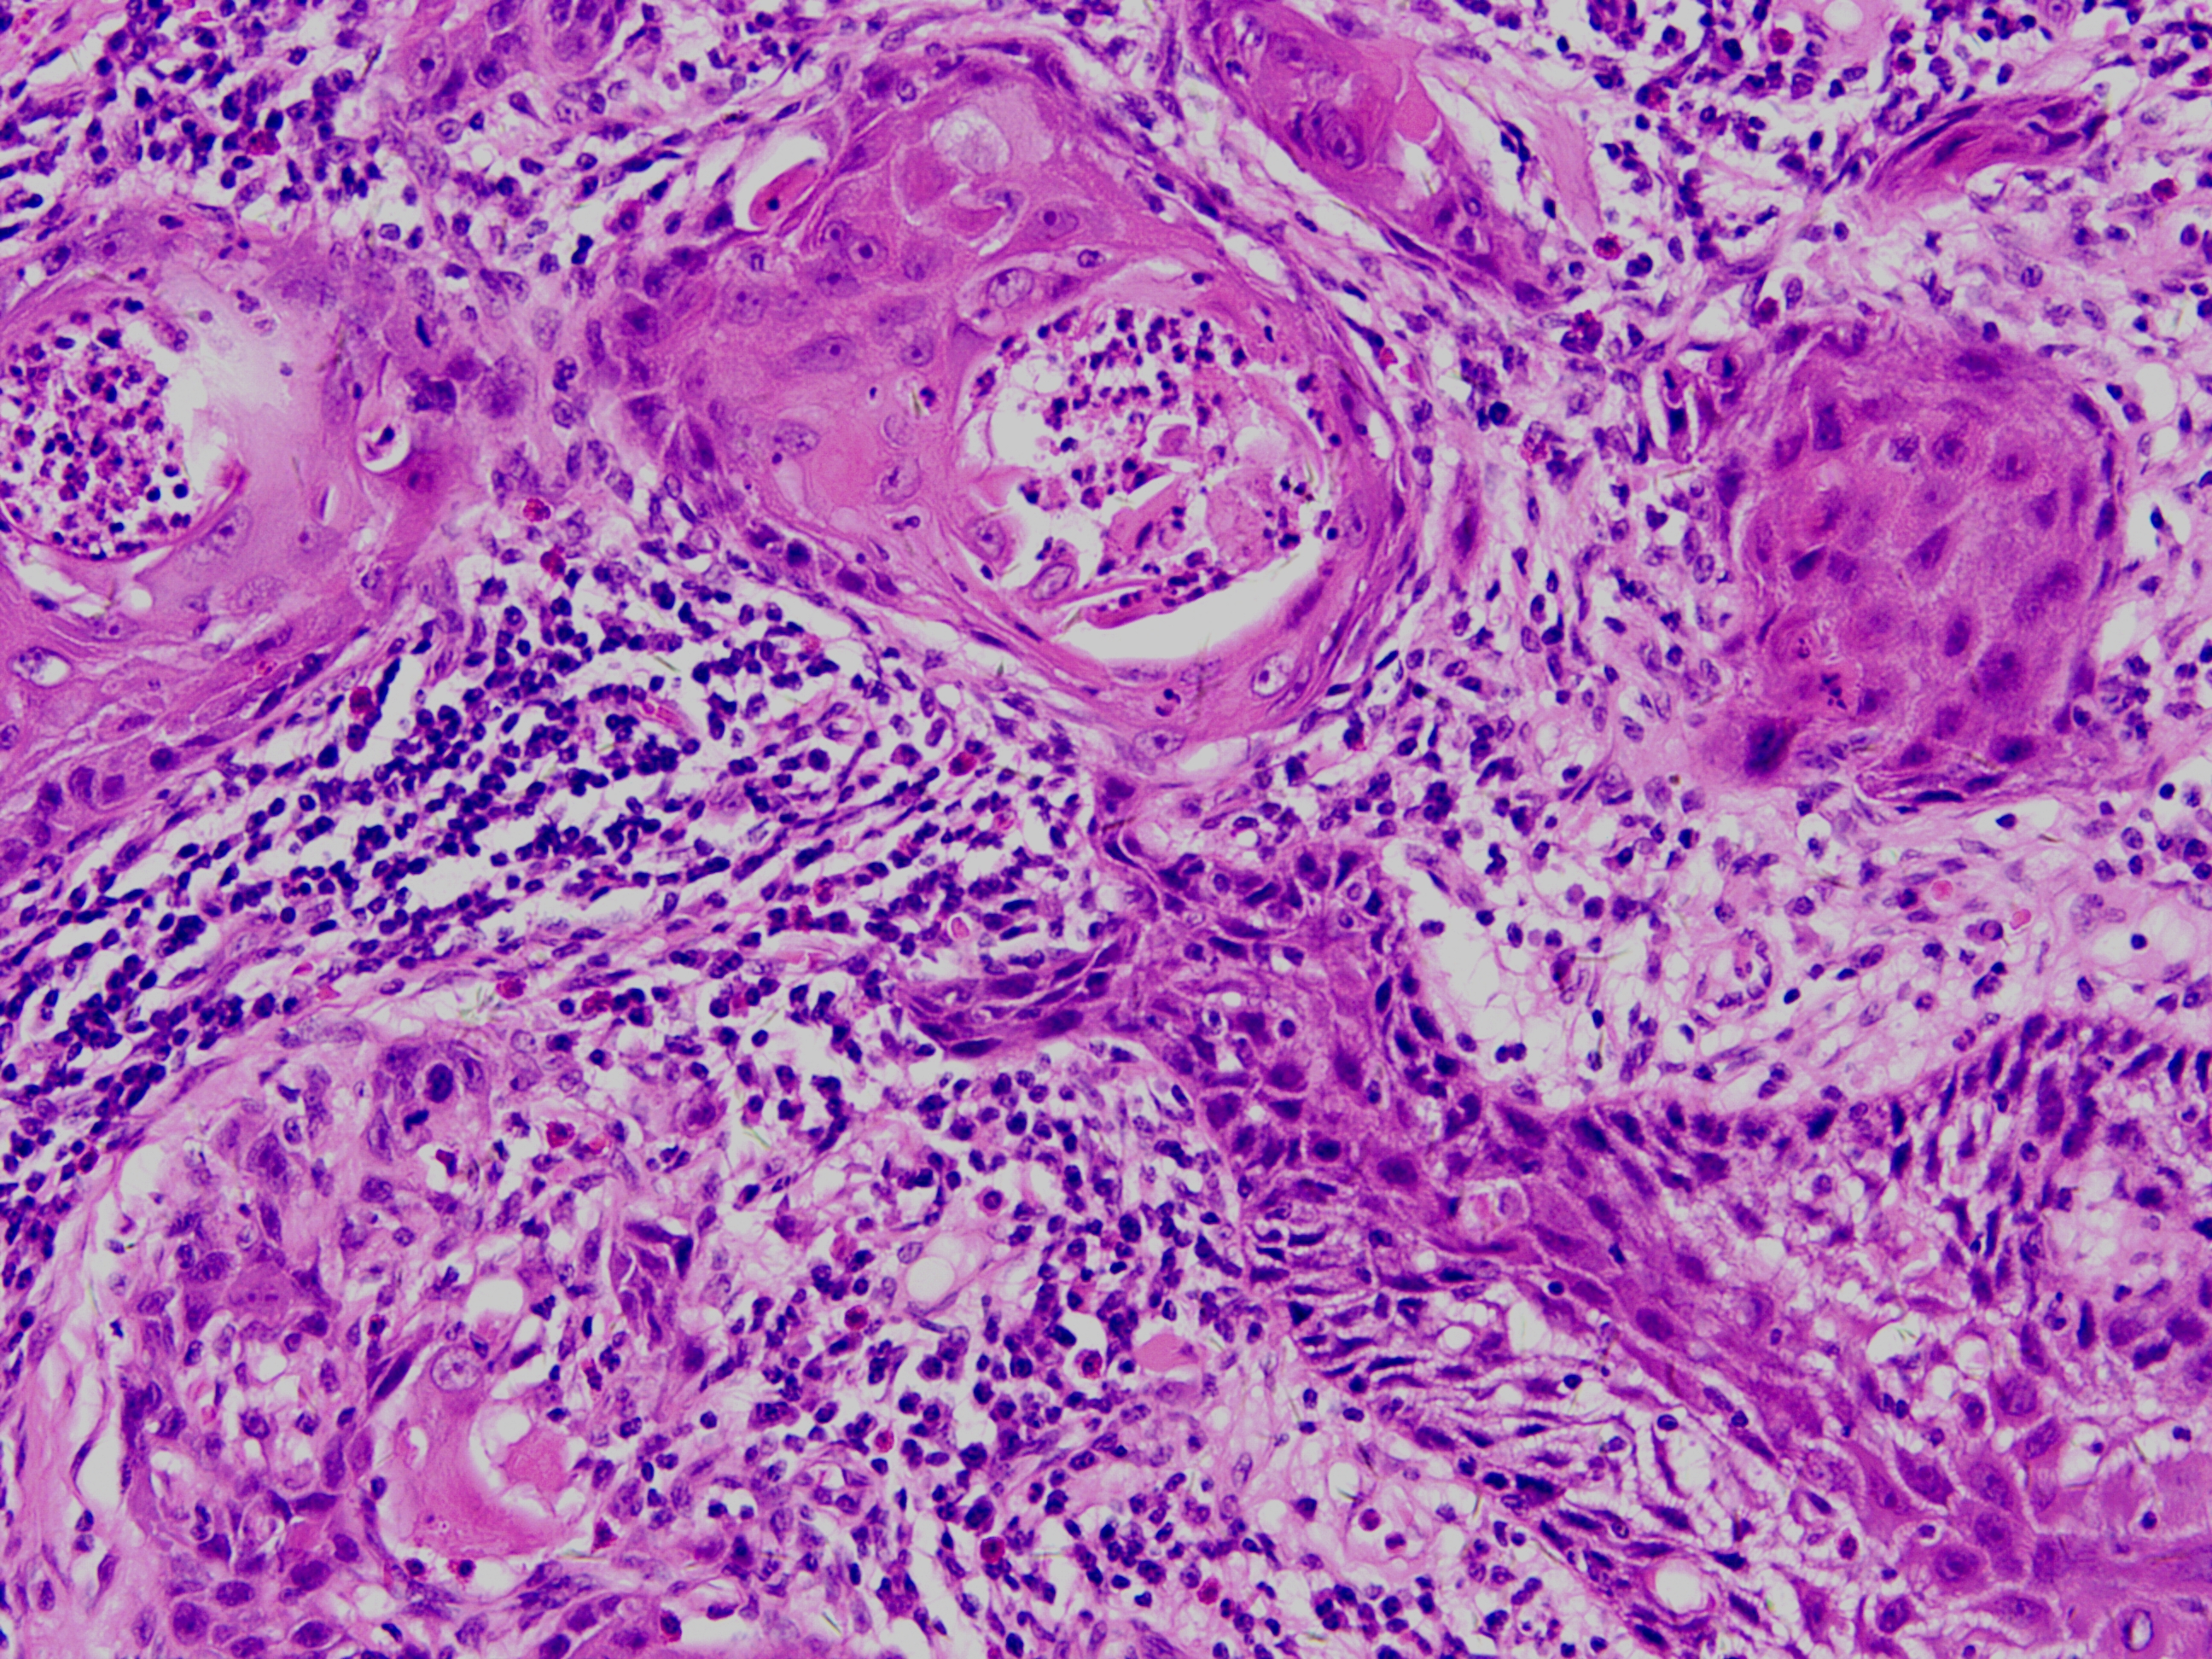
Figure 1. H&E, original magnification x200.
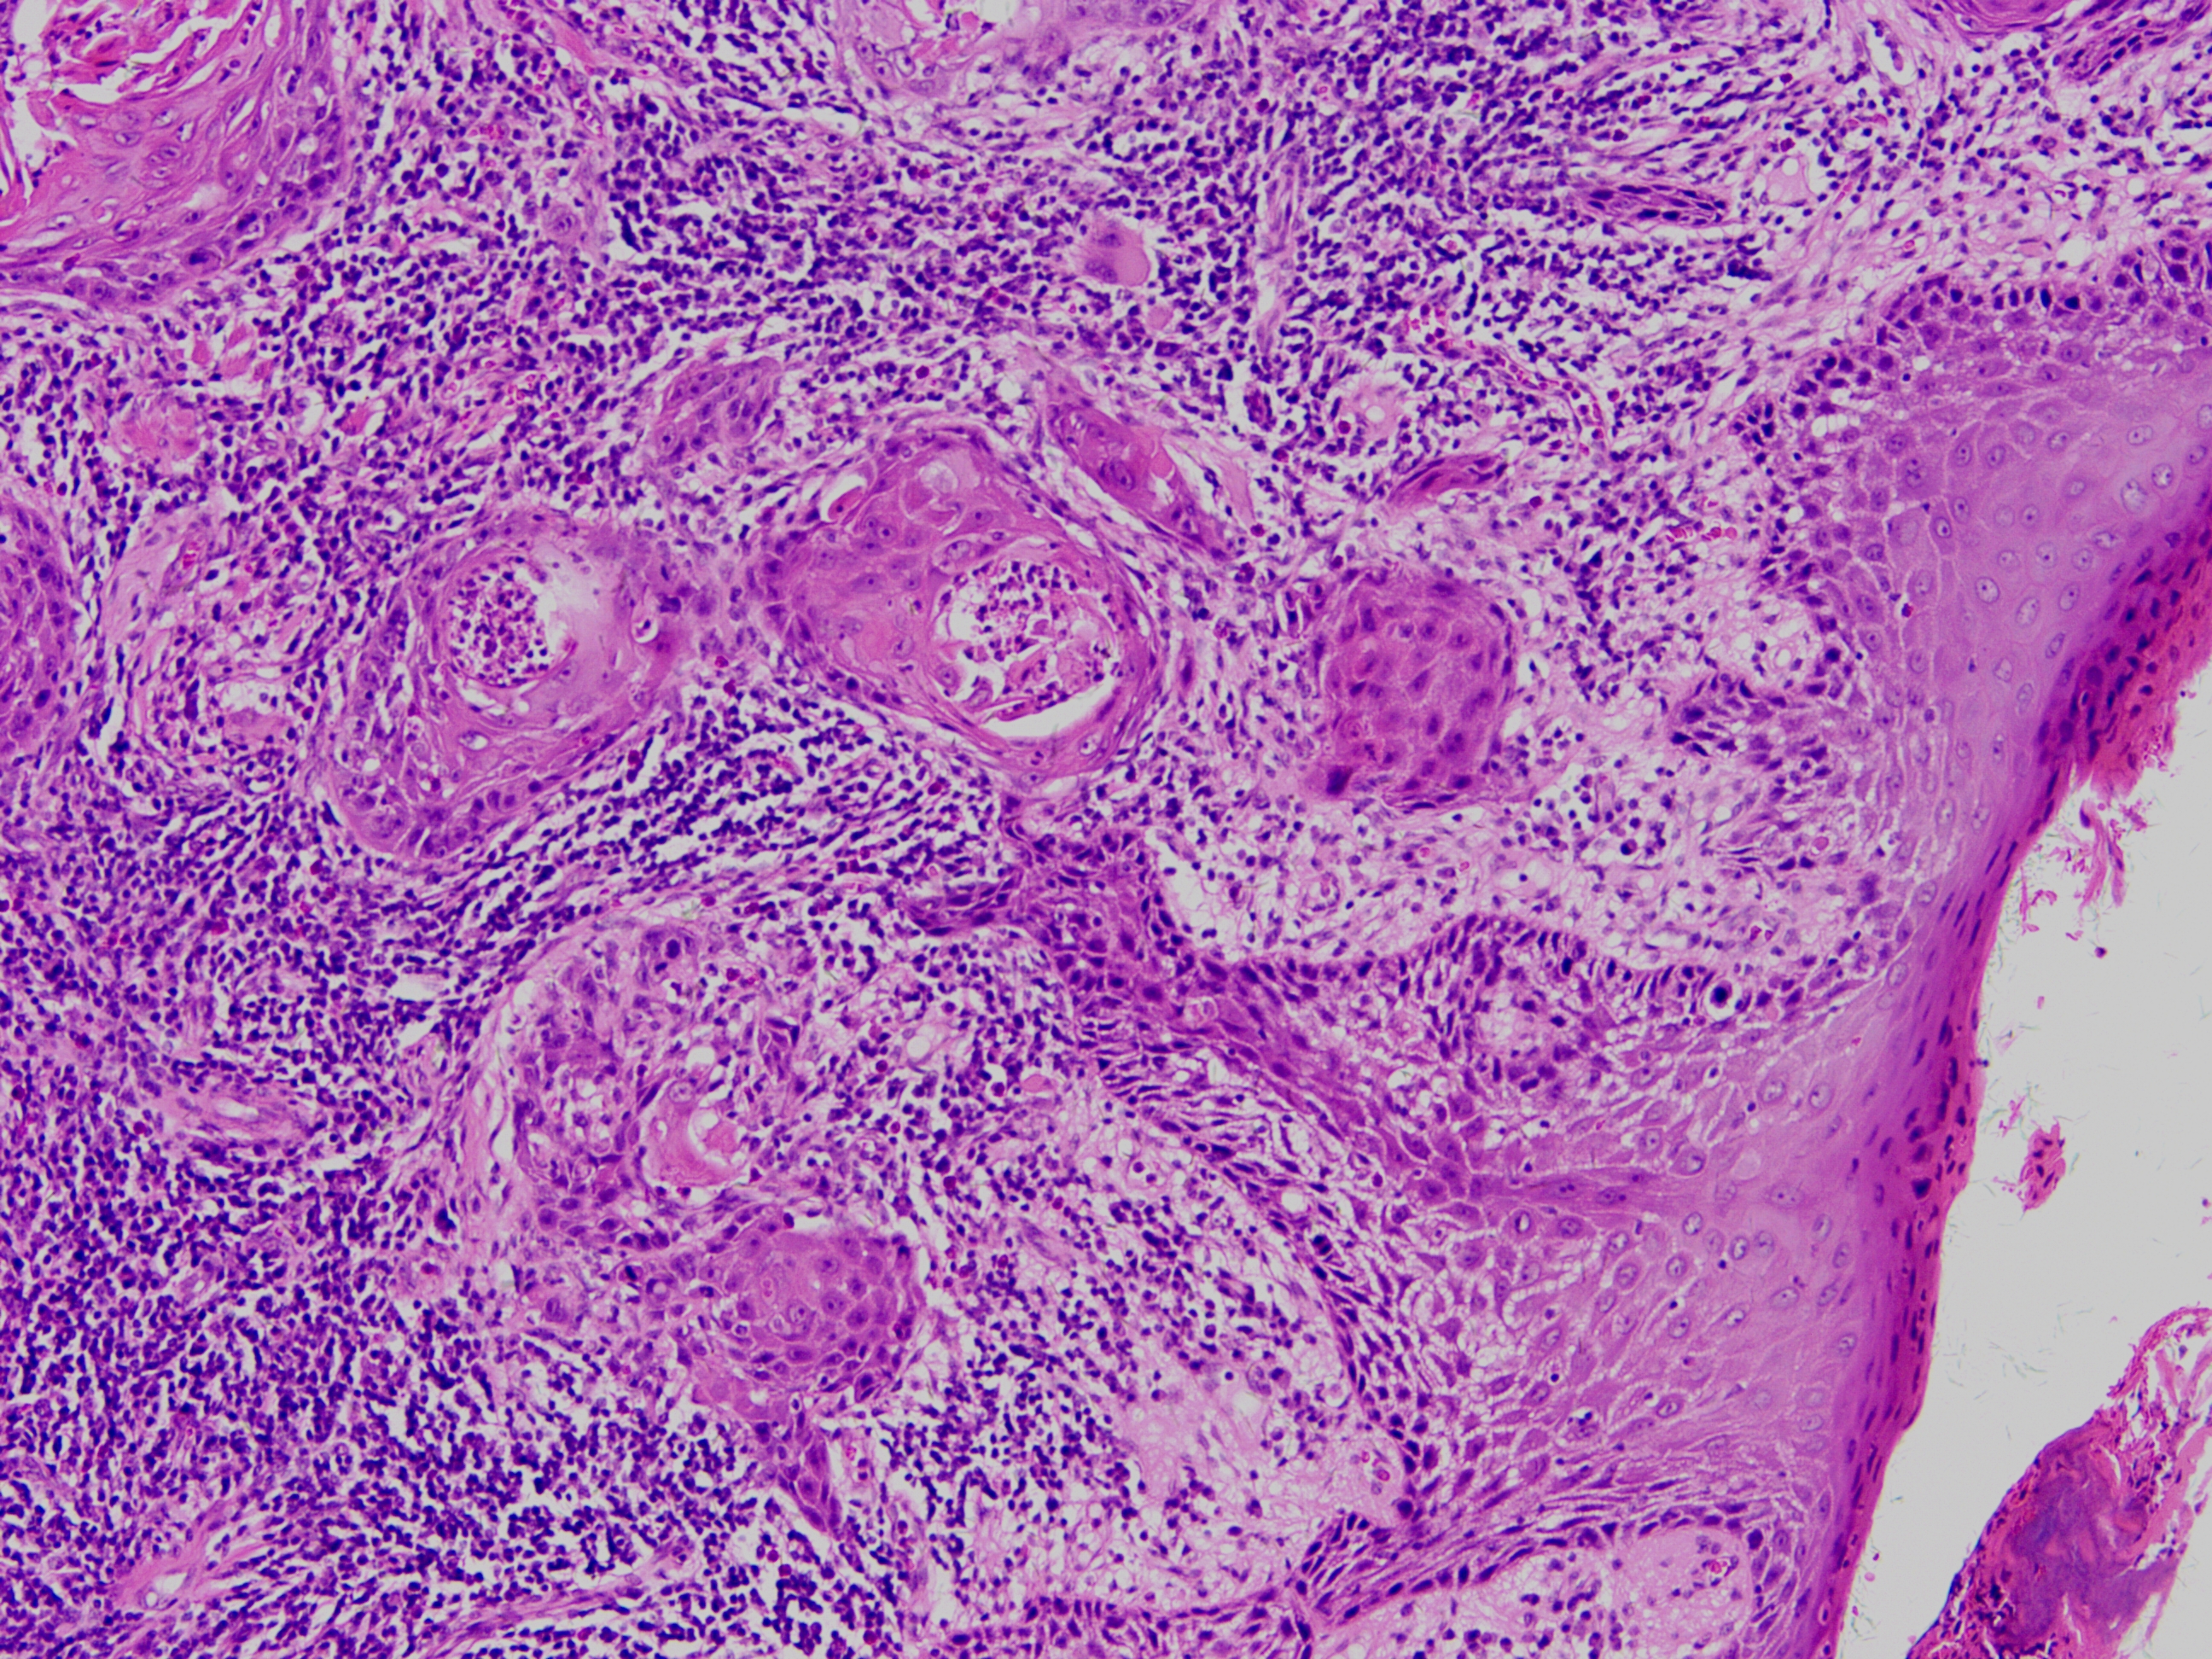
Figure 2. H&E, original magnification x100.
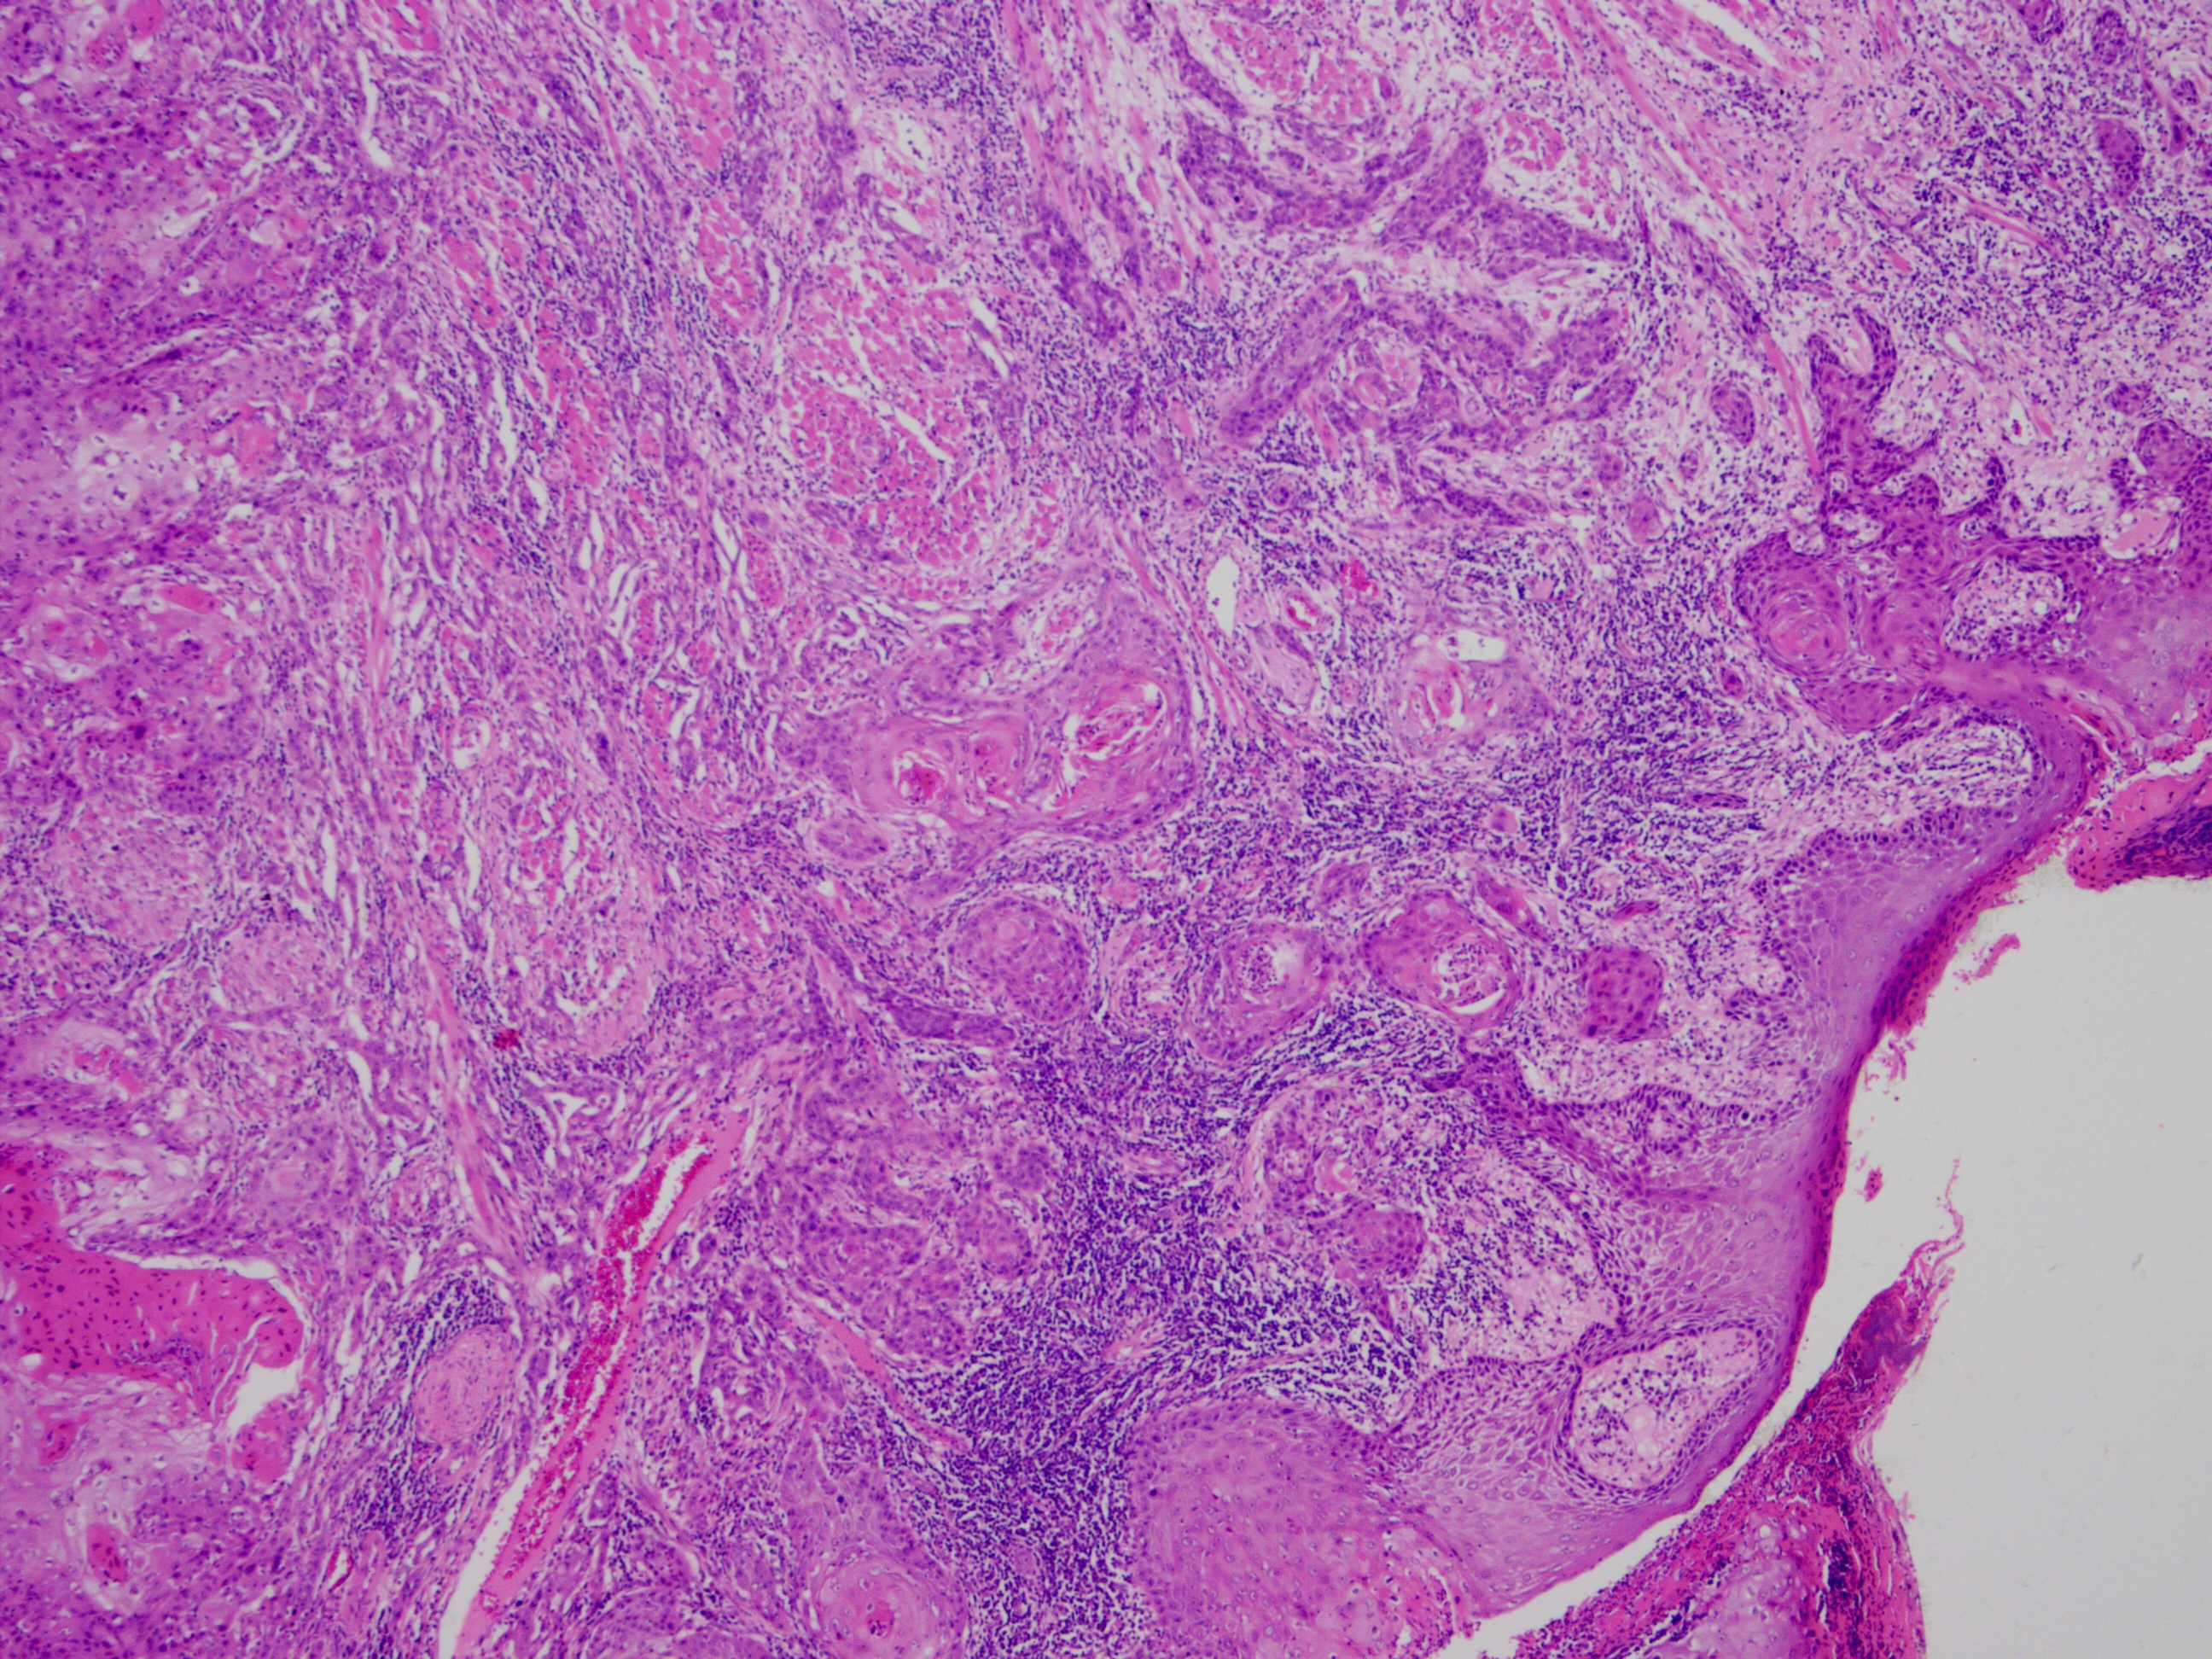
Figure 3. H&E, original magnification x40.
H&E section from the tongue showing the lesion.
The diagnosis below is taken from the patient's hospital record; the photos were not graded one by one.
Pathology gave a diagnosis of squamous cell carcinoma, moderately differentiated.